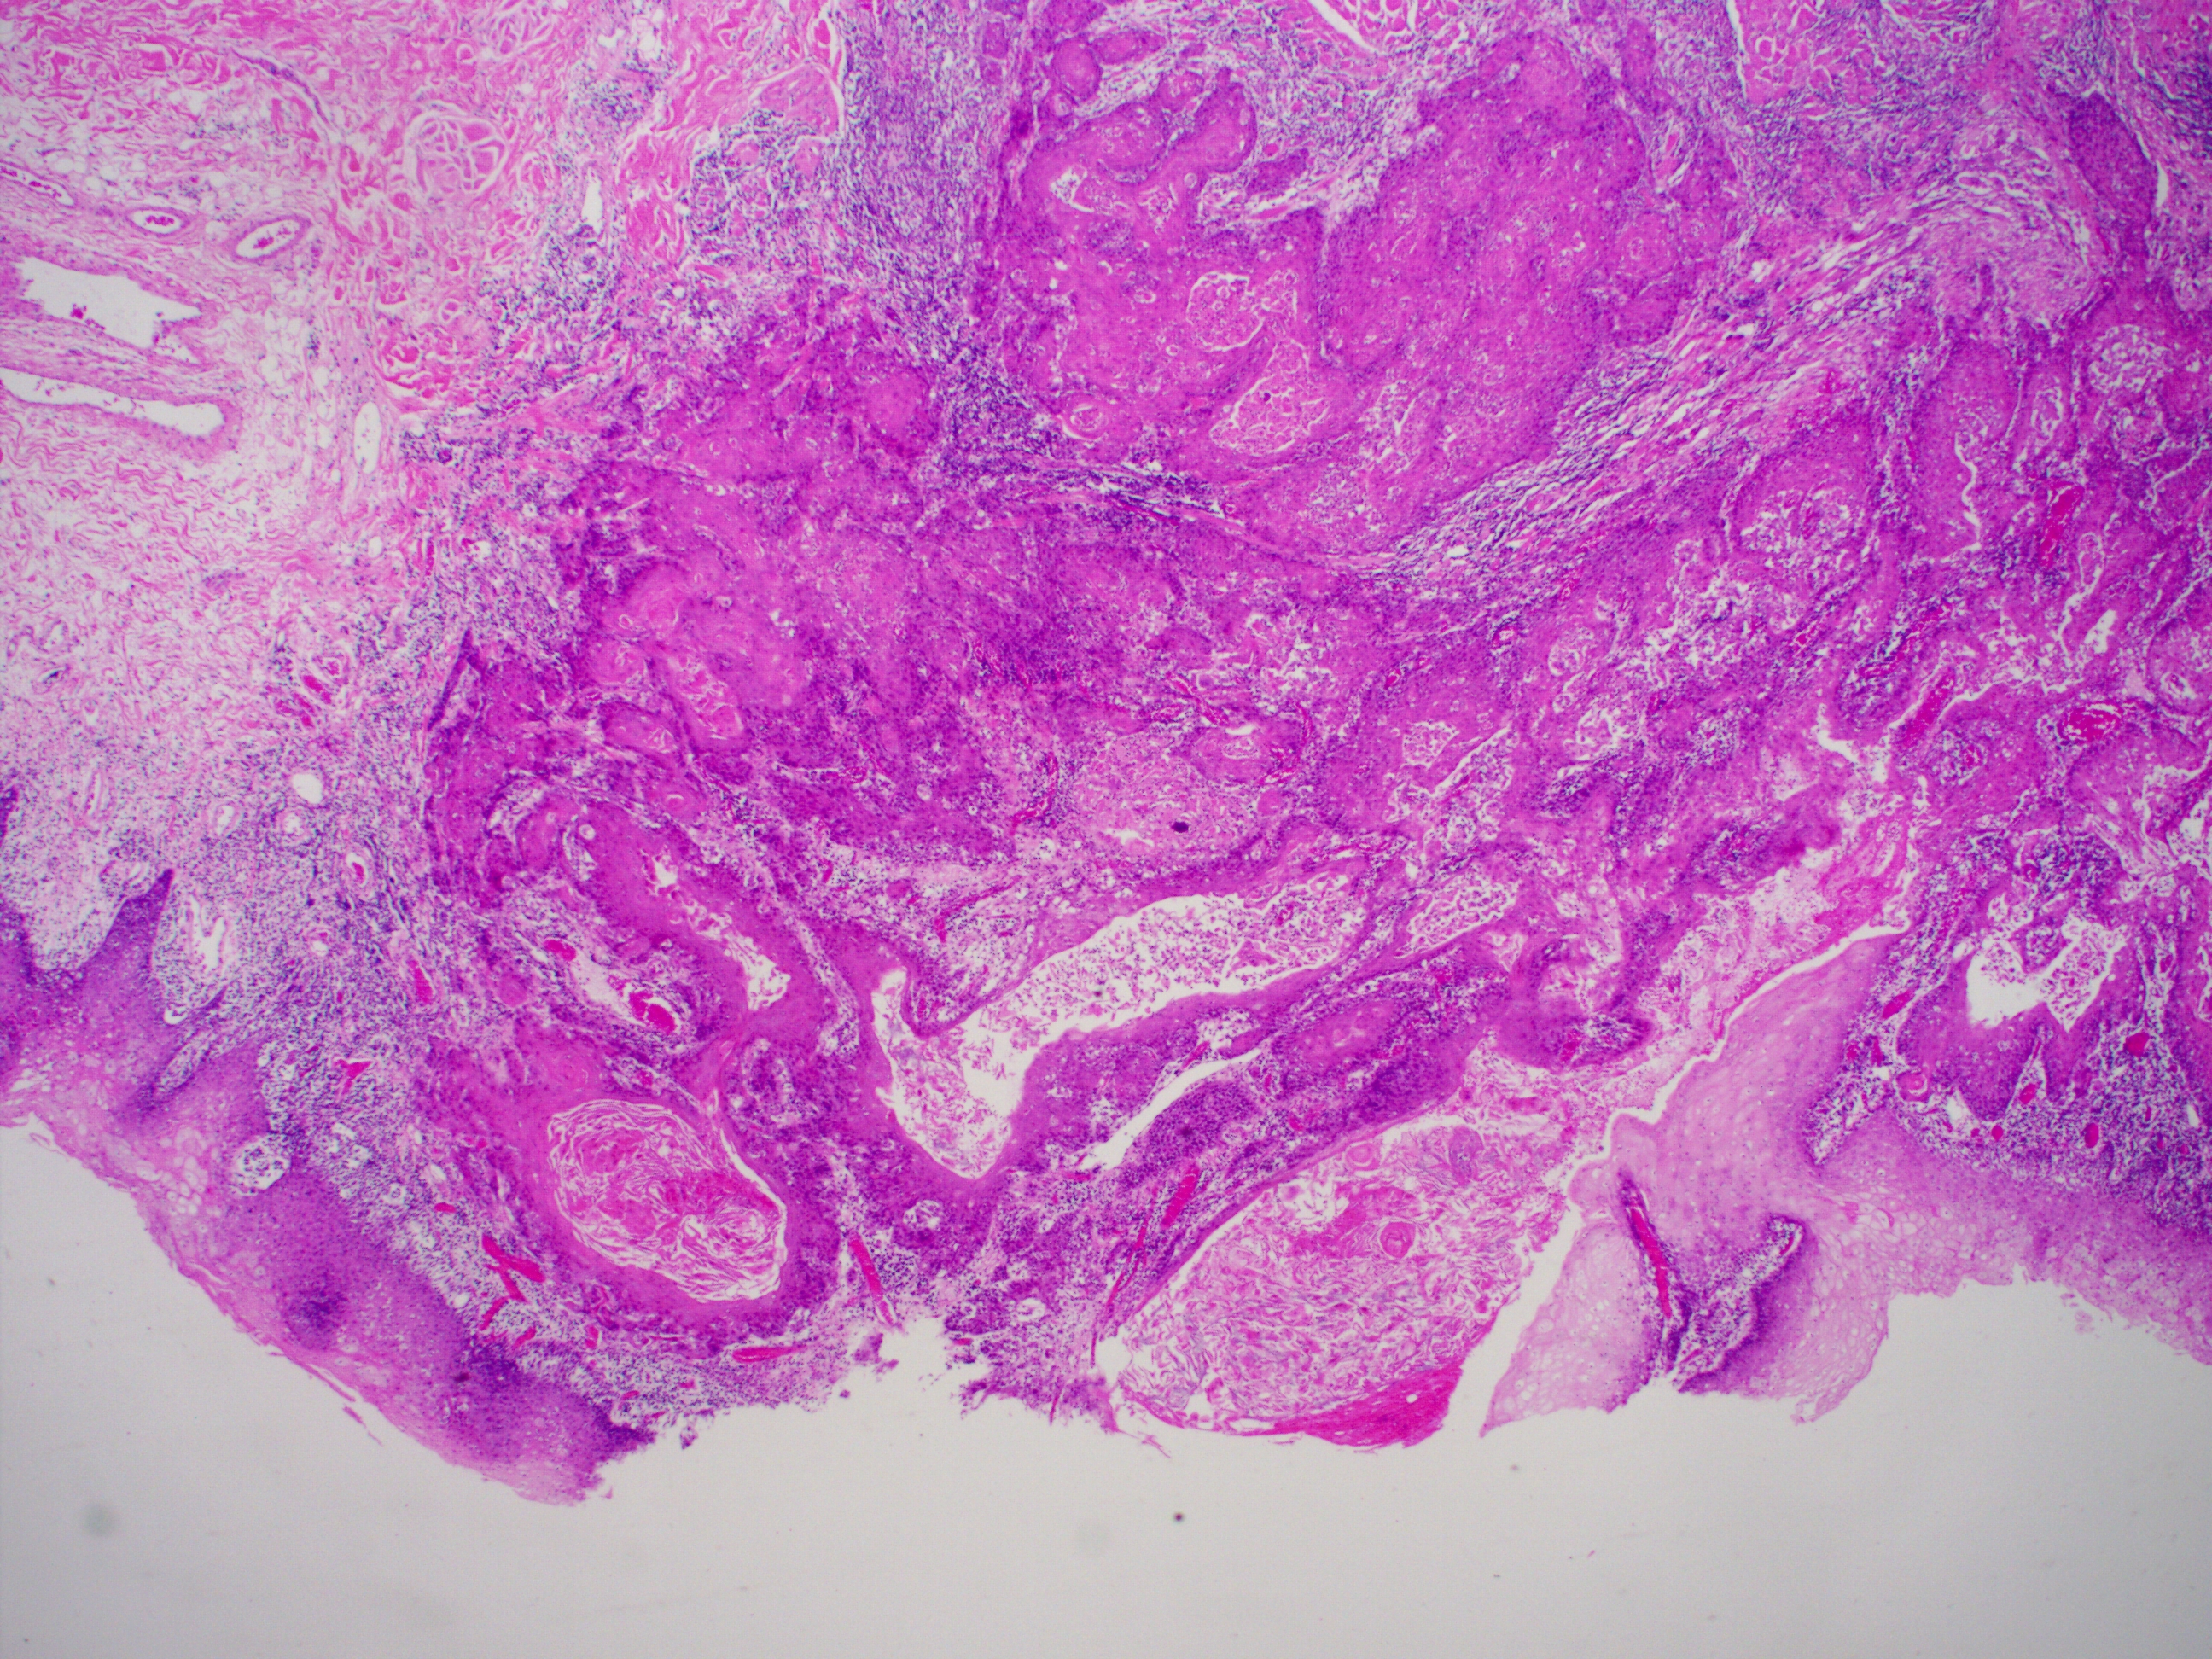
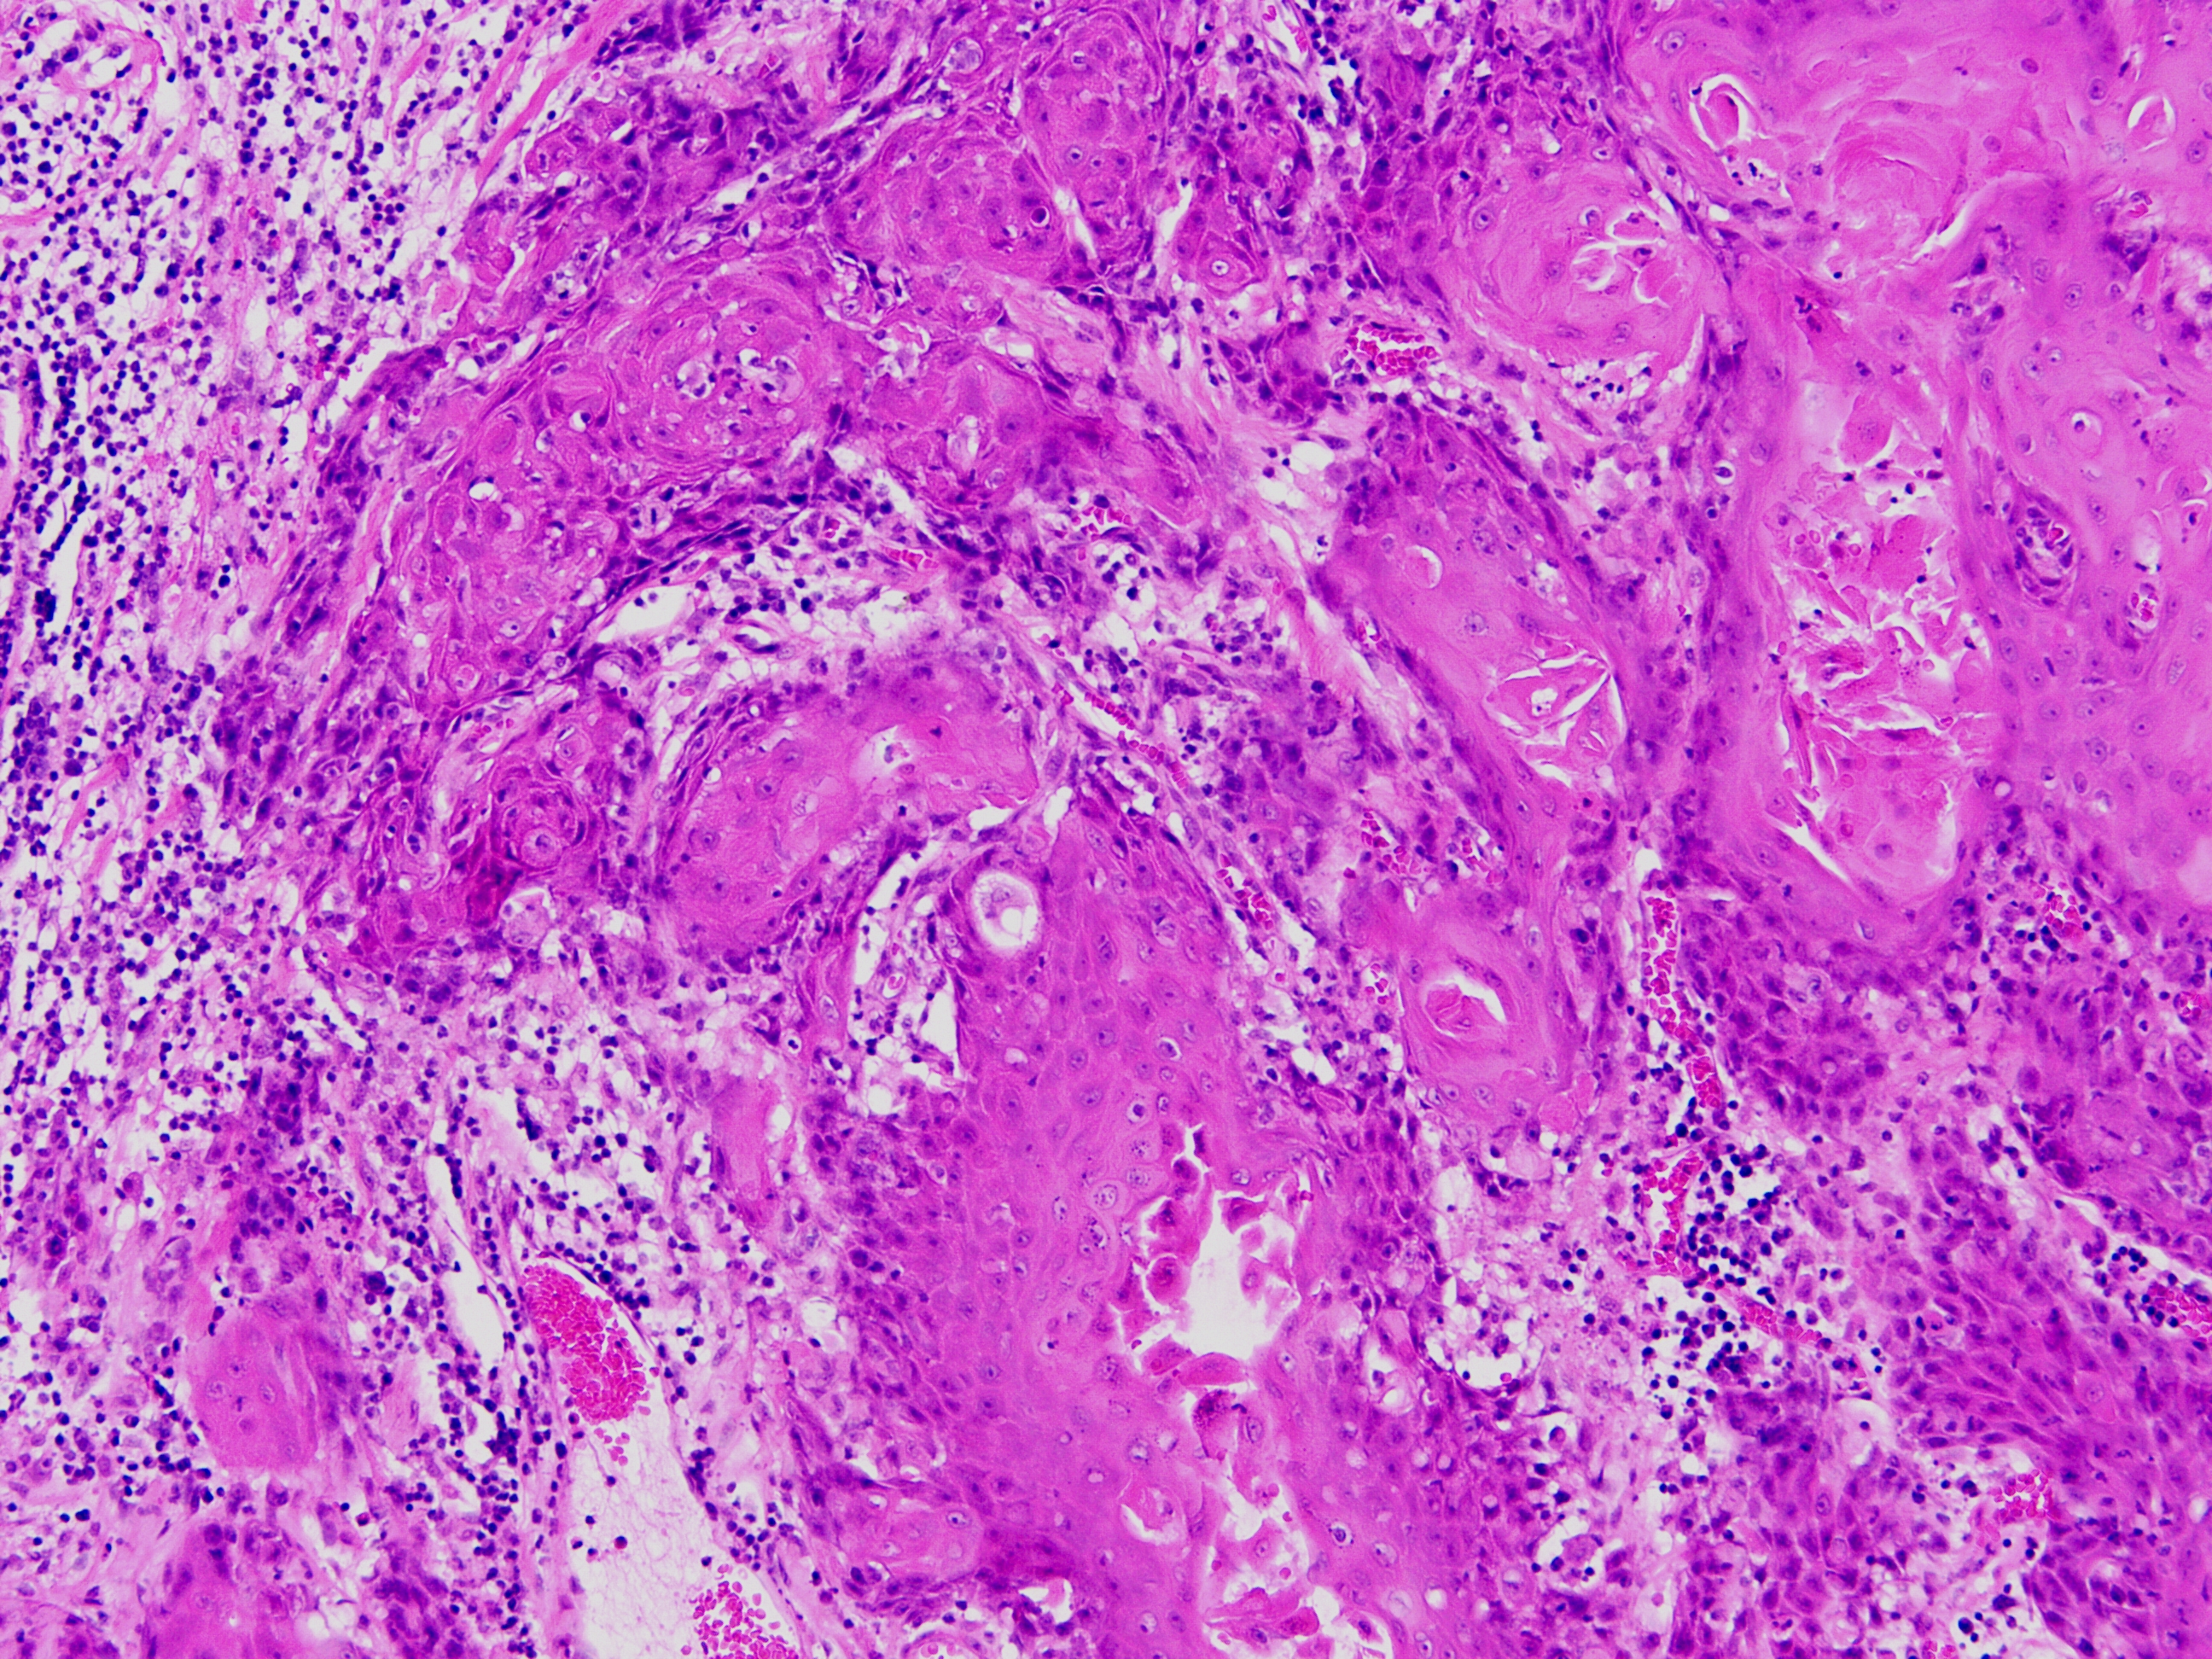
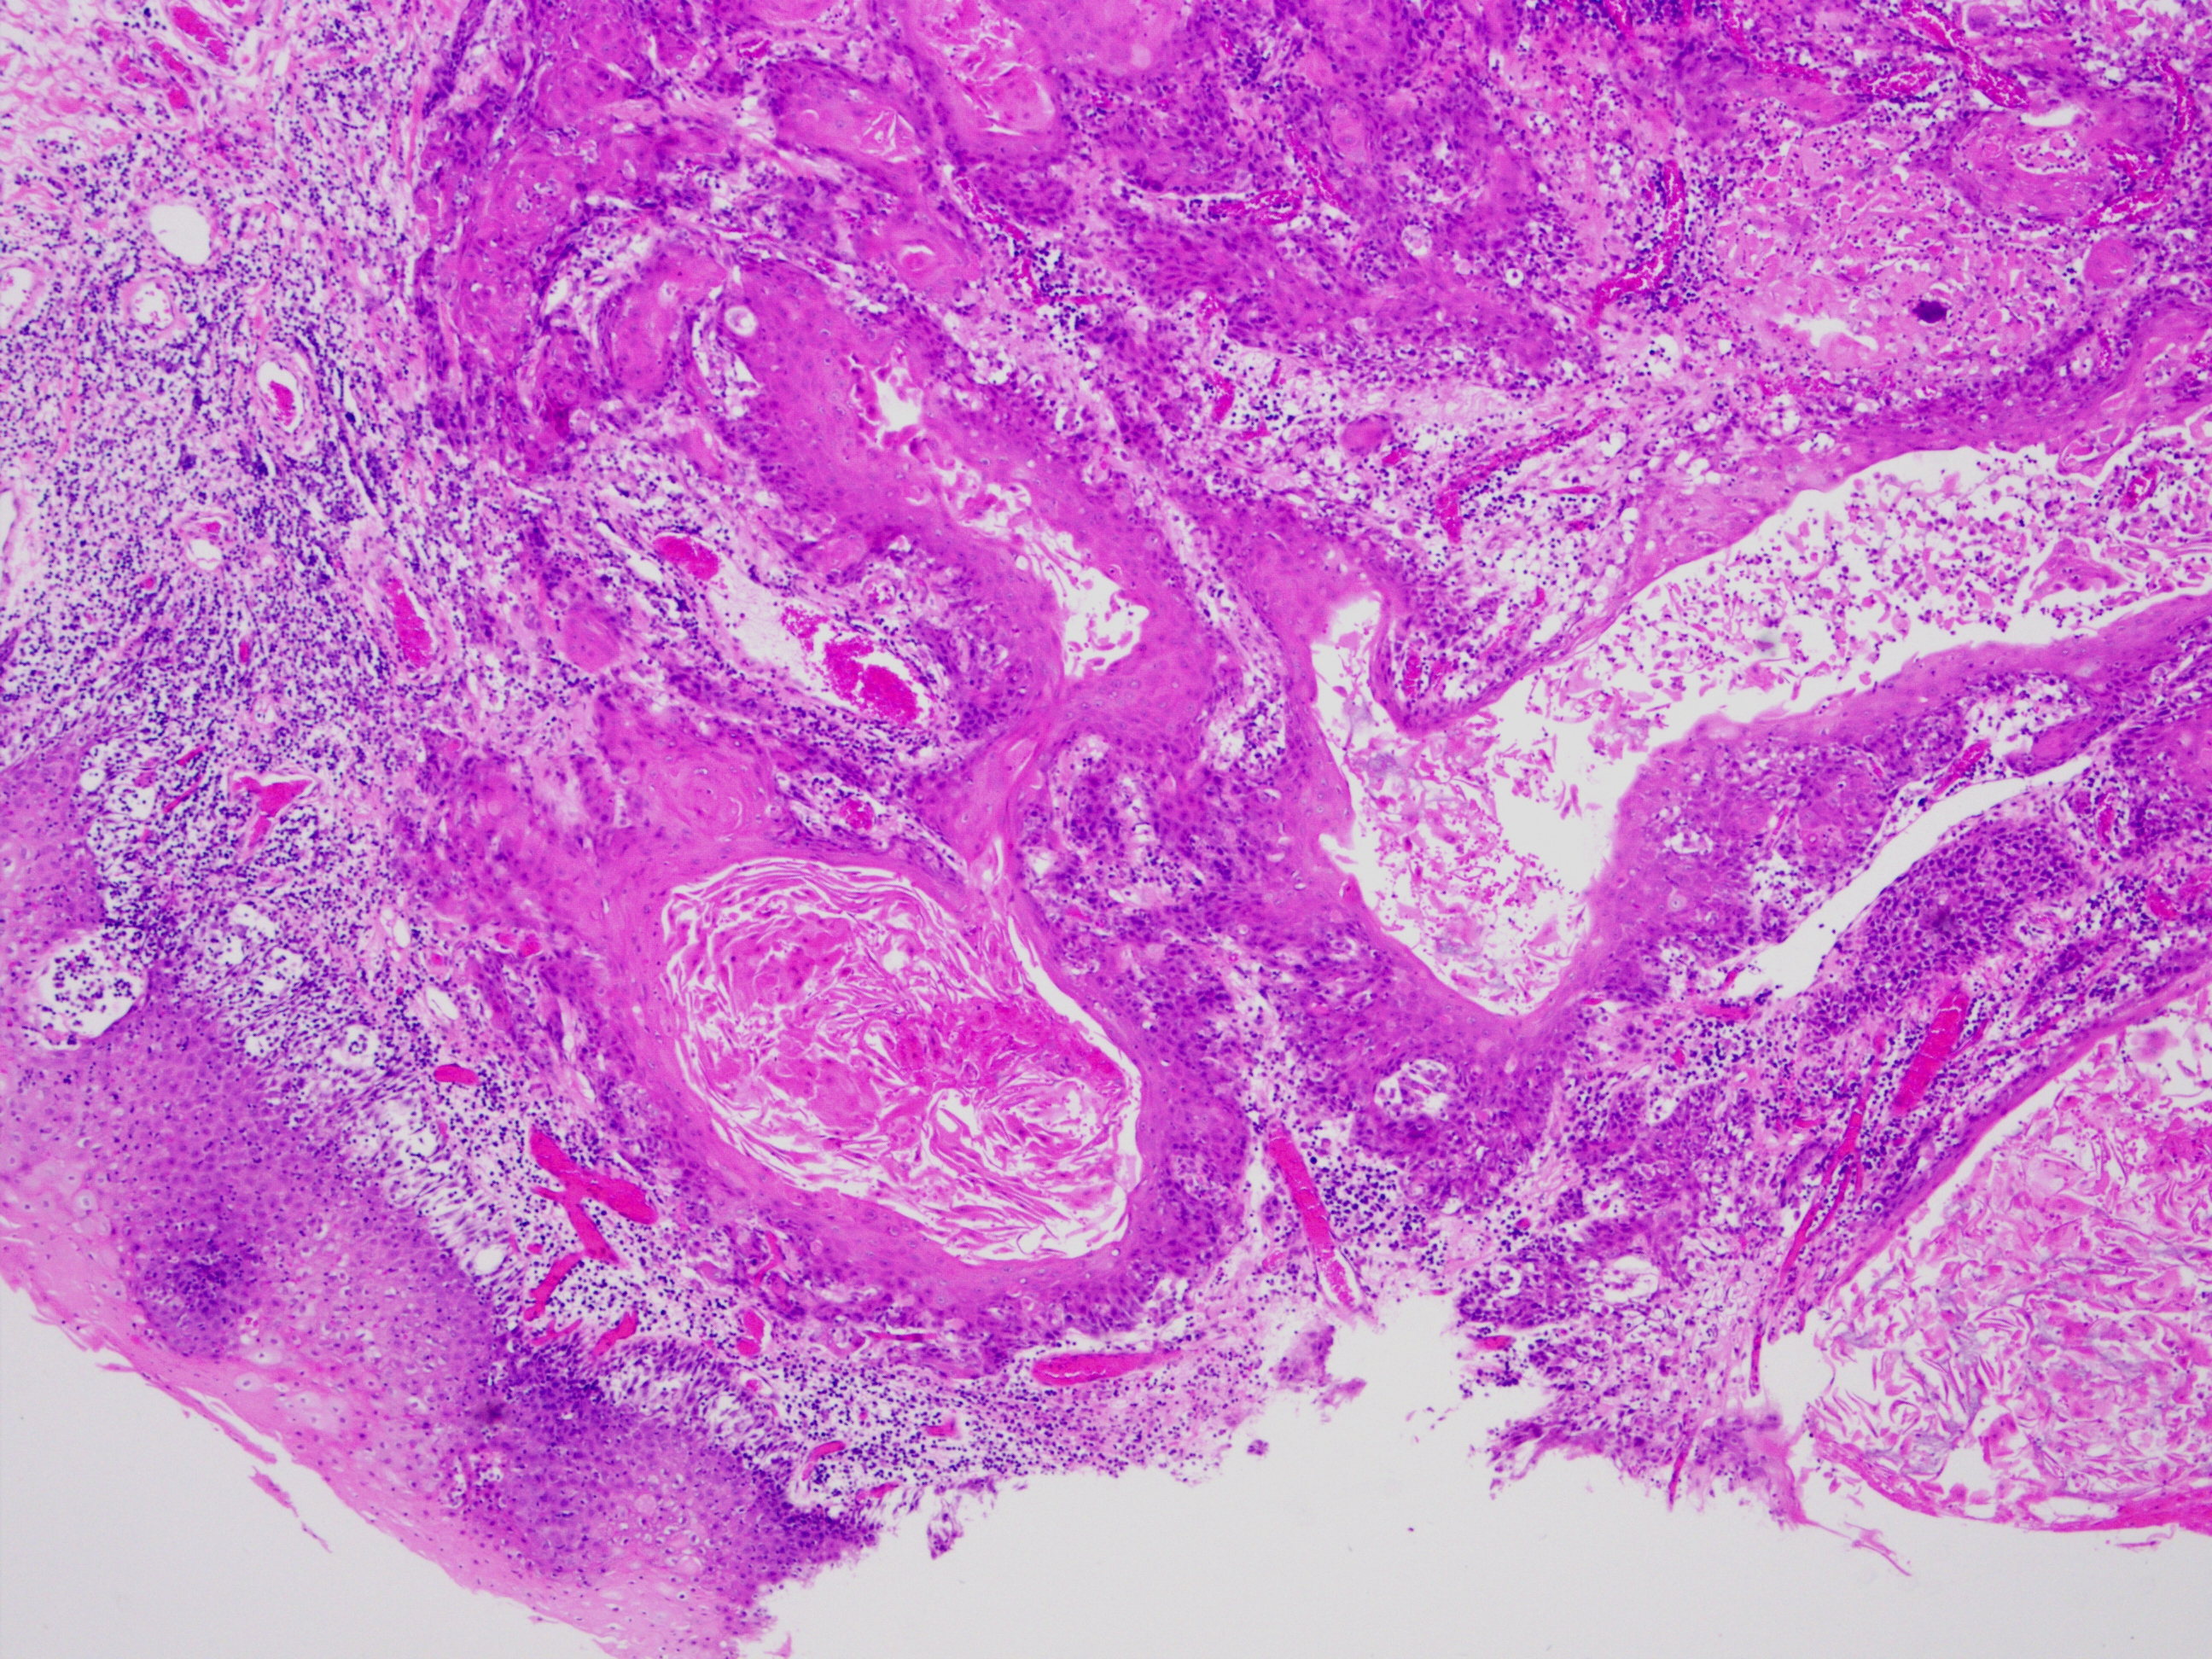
H&E-stained tissue from a patient who had surgery for a lesion of the inner cheek. The photos show the tumor at ×20, ×100 and ×40, in that order.
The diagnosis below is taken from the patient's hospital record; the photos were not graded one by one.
The tumor was diagnosed as moderately differentiated squamous cell carcinoma (G2).